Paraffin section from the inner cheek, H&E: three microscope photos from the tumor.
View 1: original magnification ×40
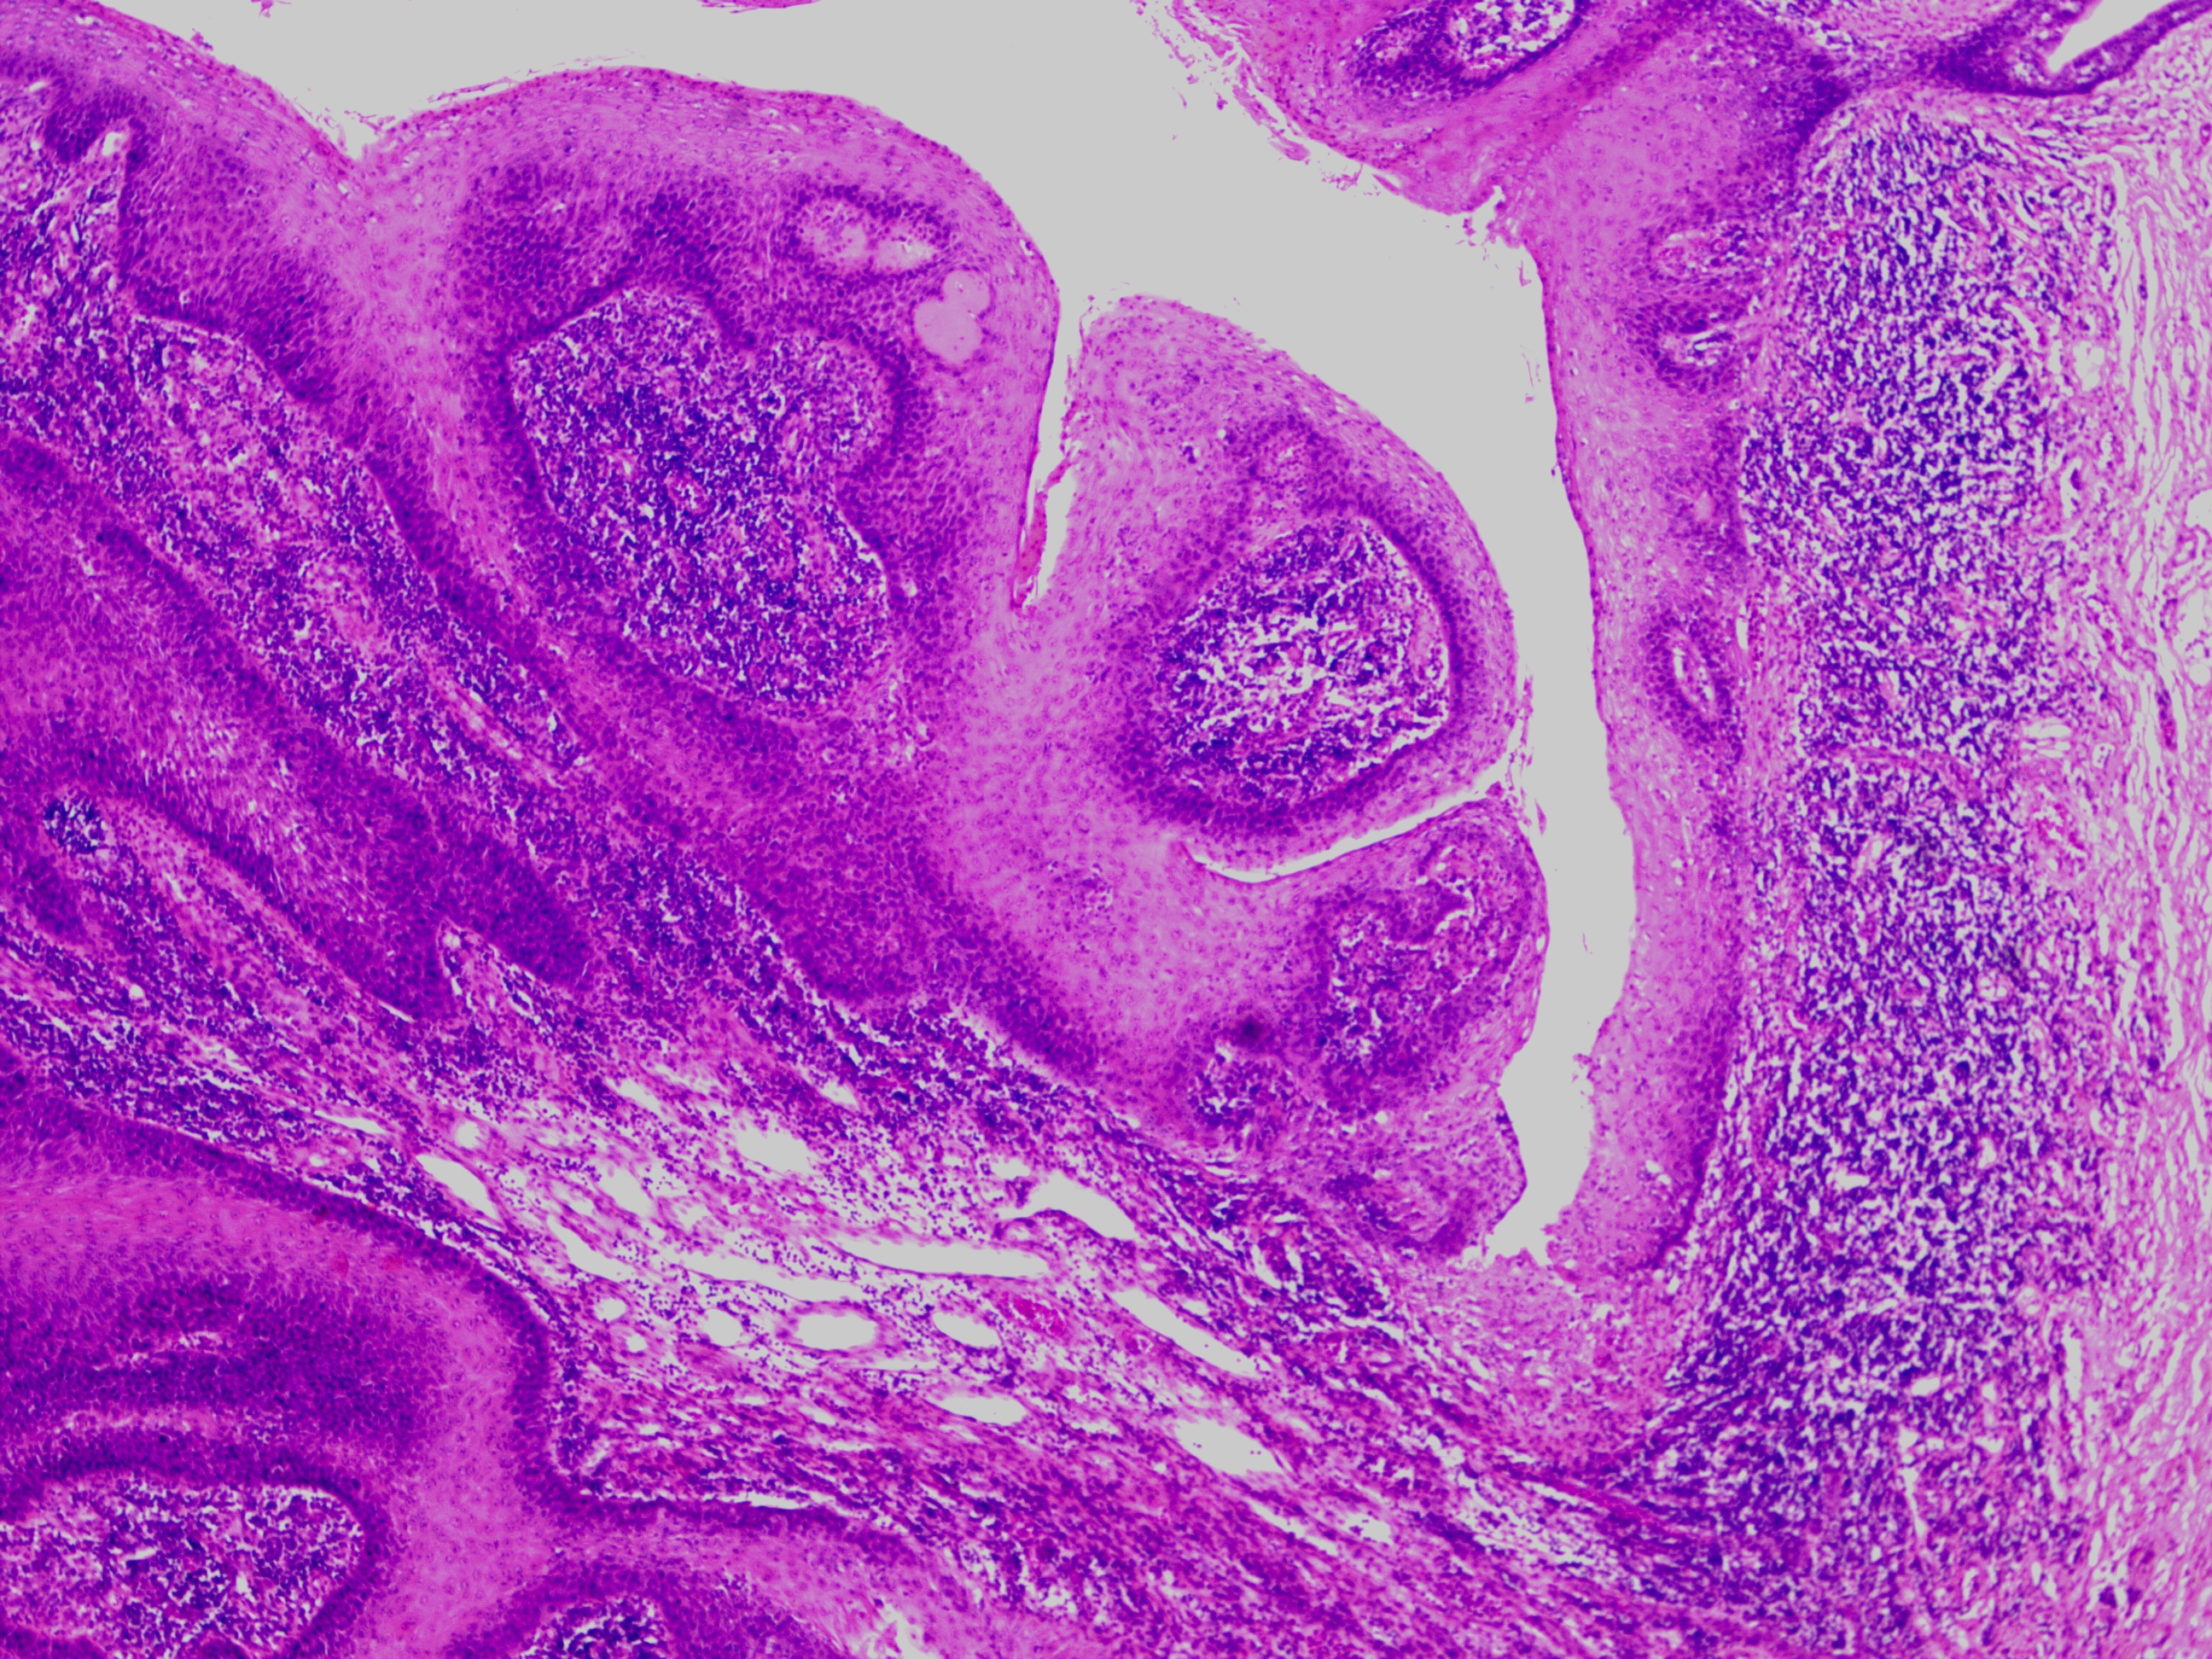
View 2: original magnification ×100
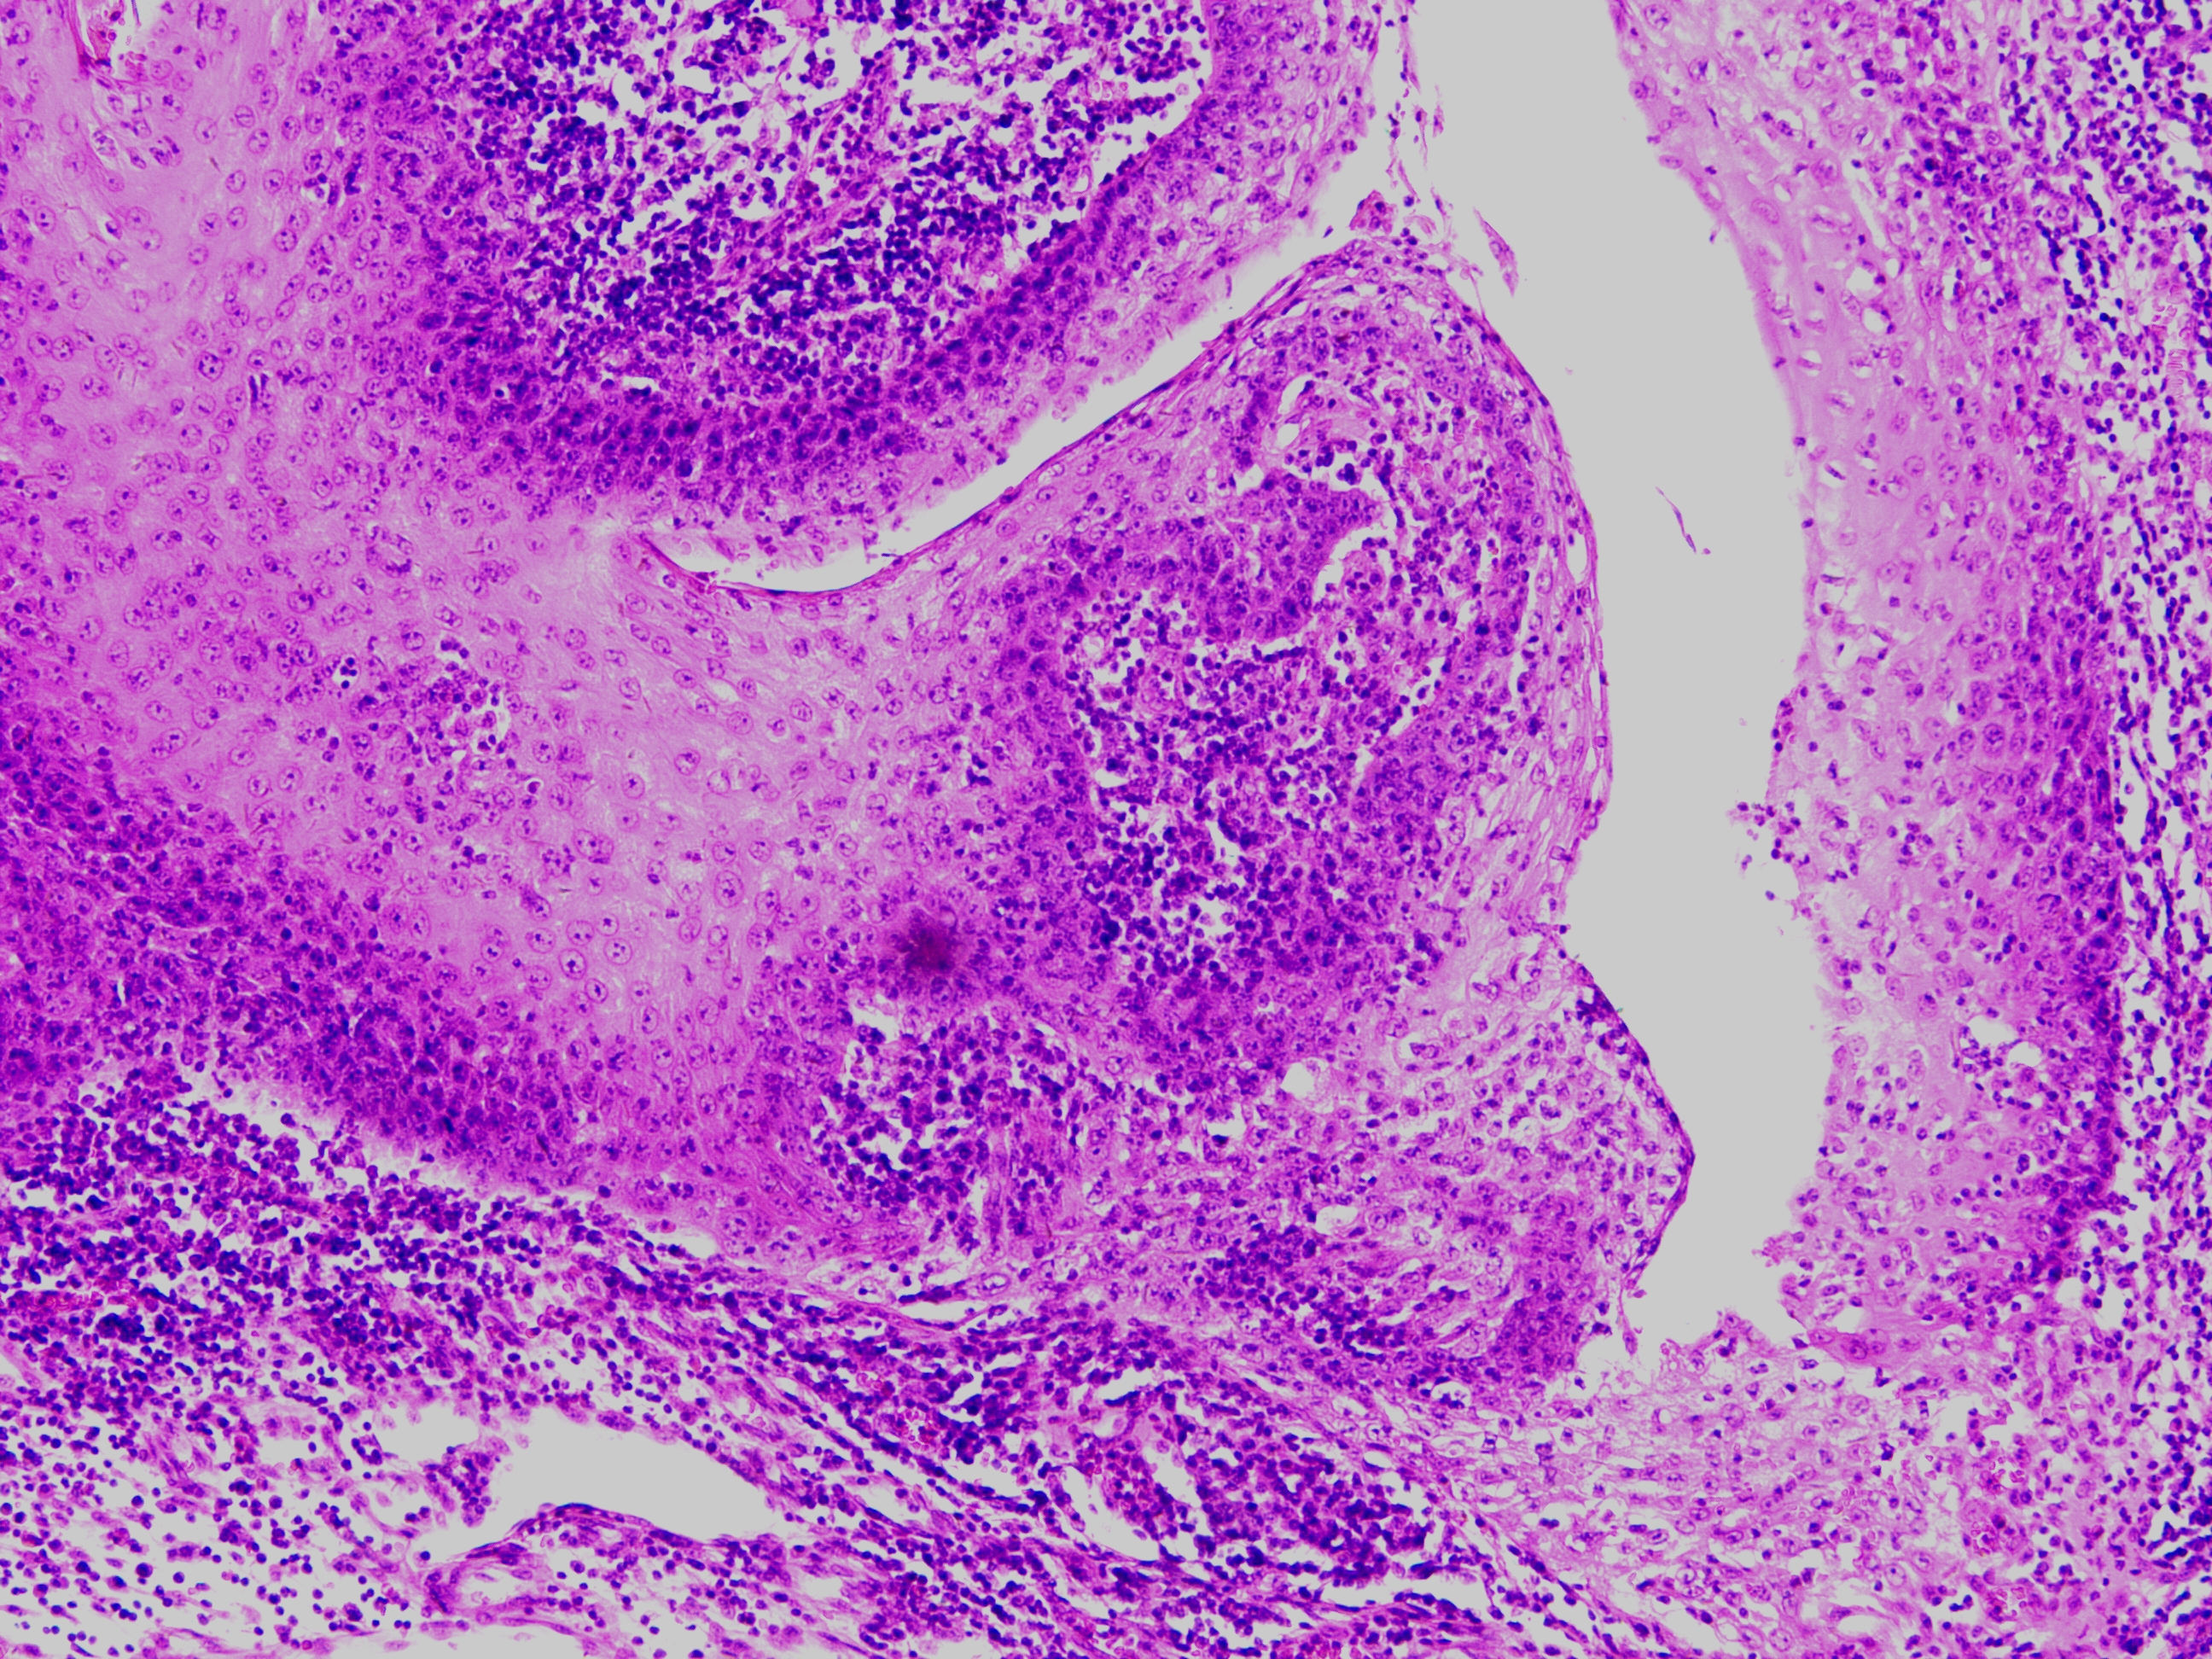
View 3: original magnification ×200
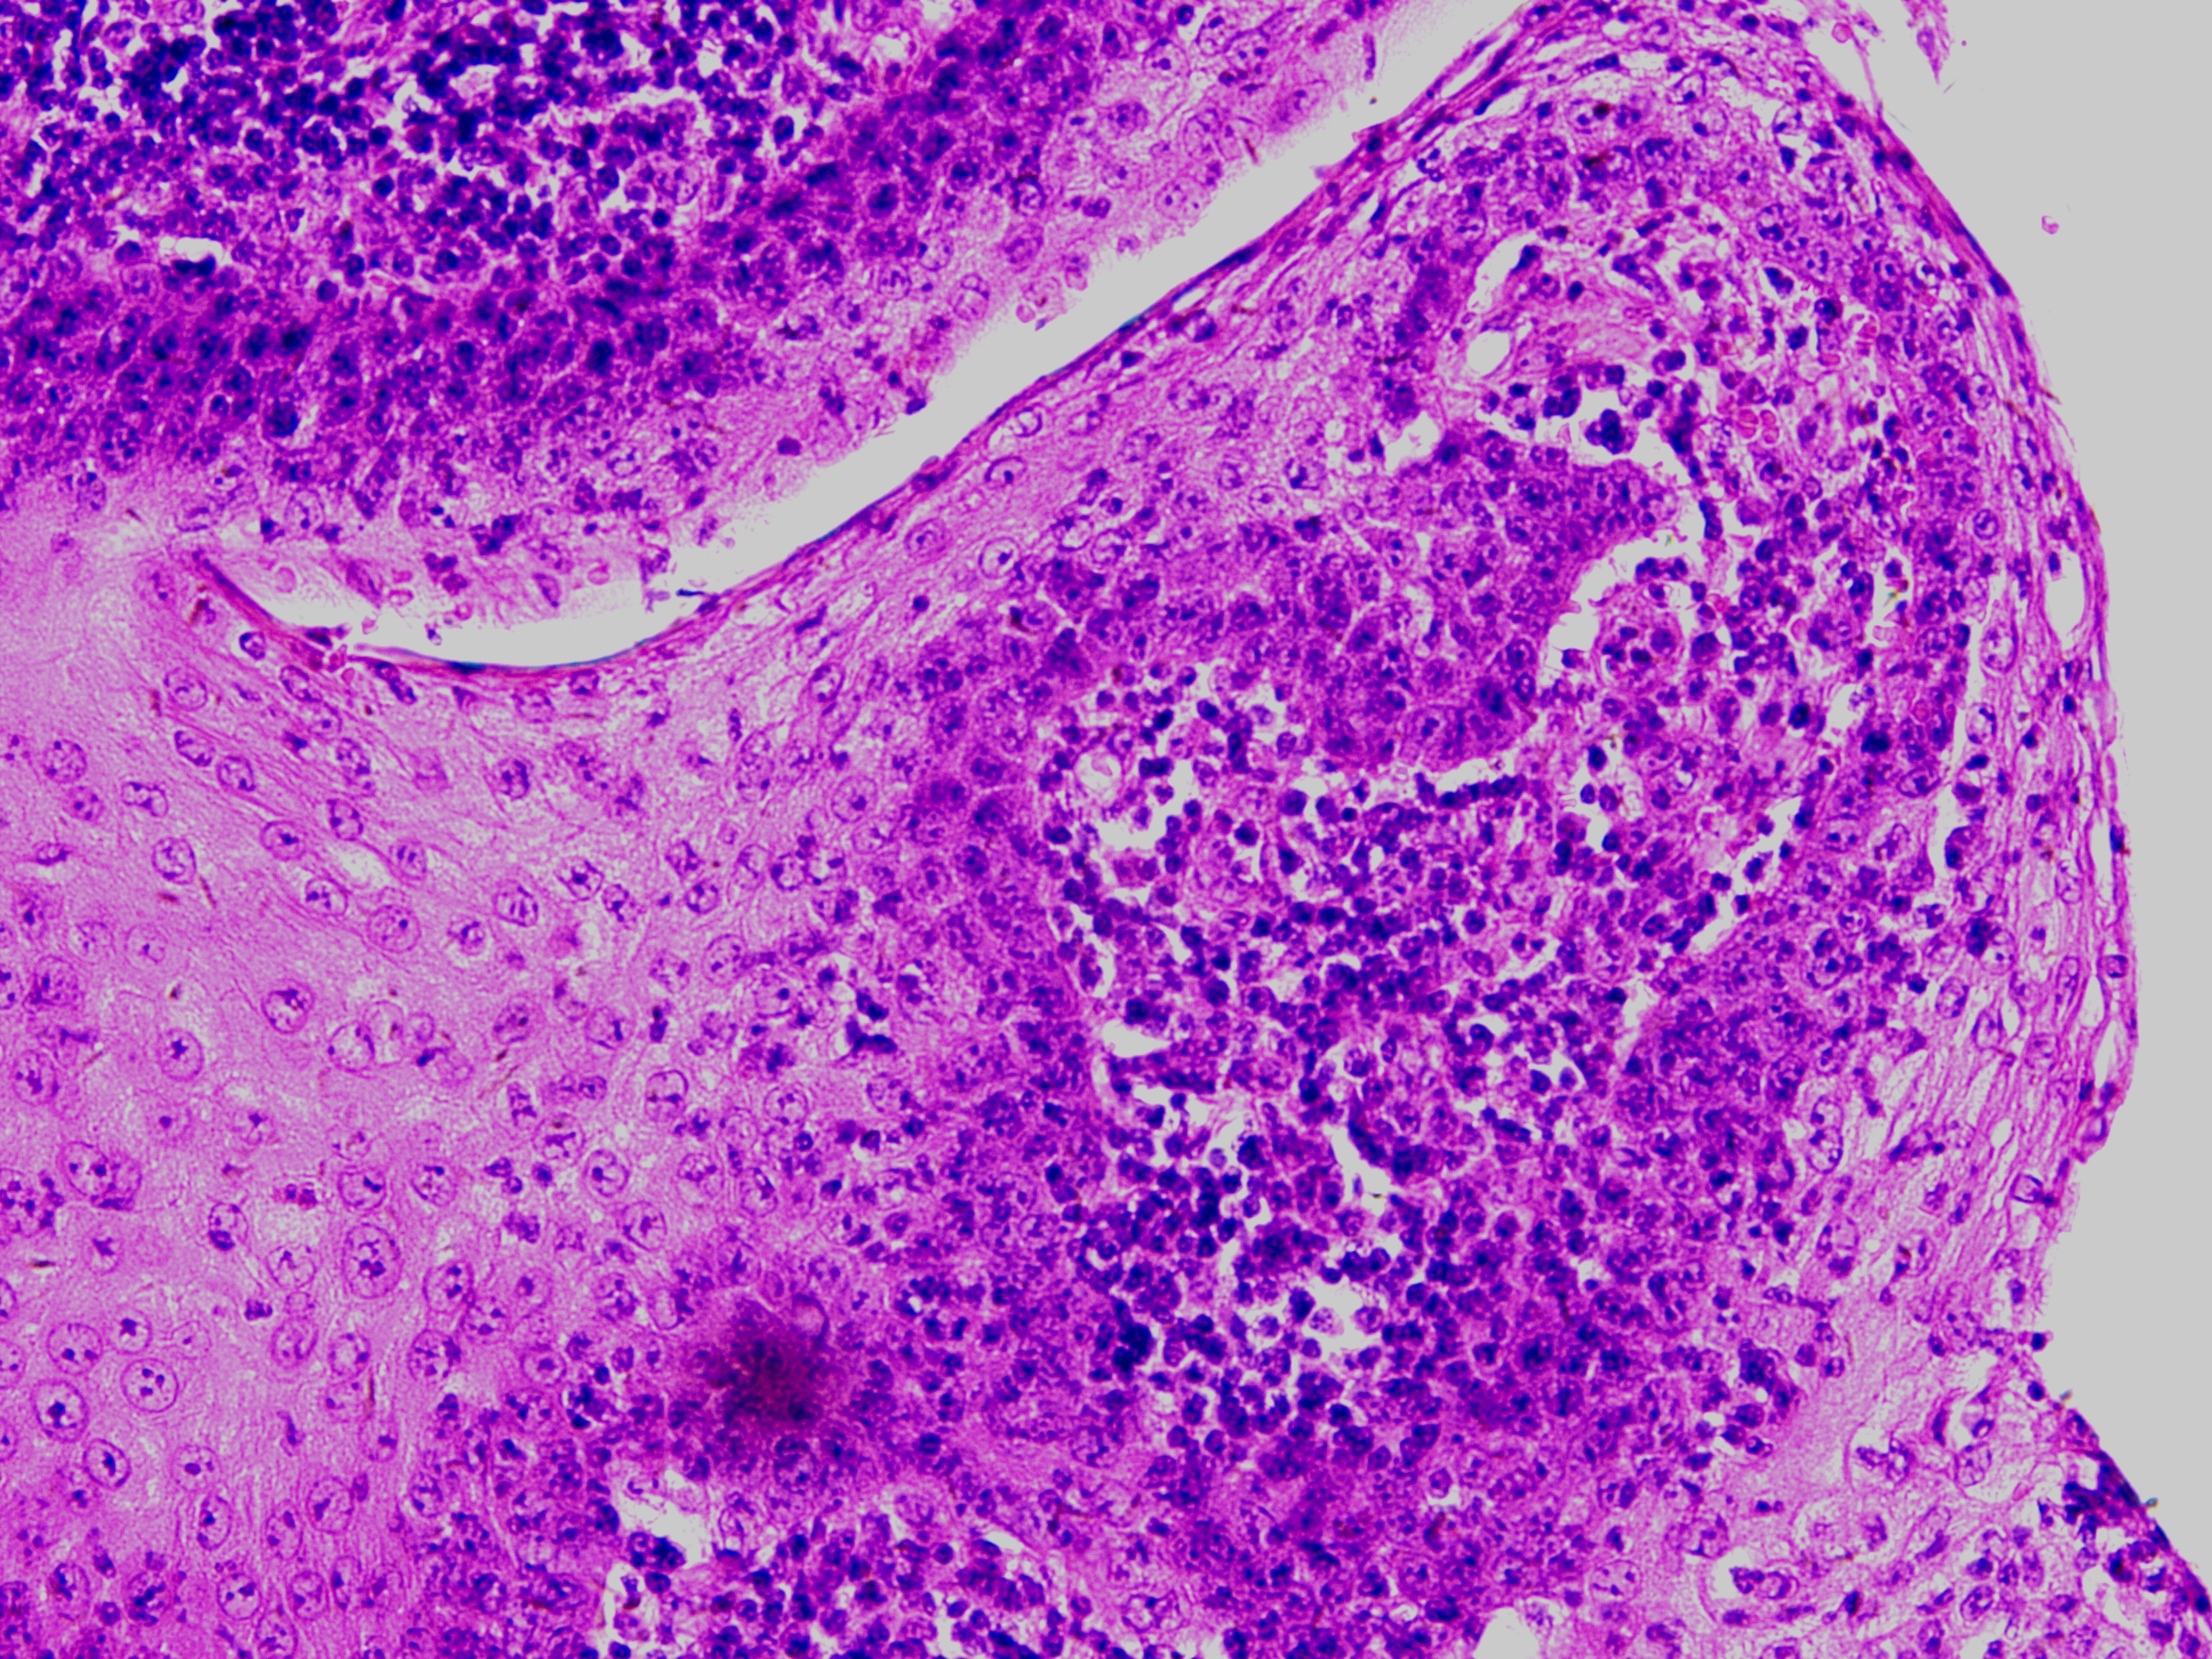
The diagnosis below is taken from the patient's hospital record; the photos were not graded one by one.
Pathology gave a diagnosis of squamous cell carcinoma (SCC), well differentiated.